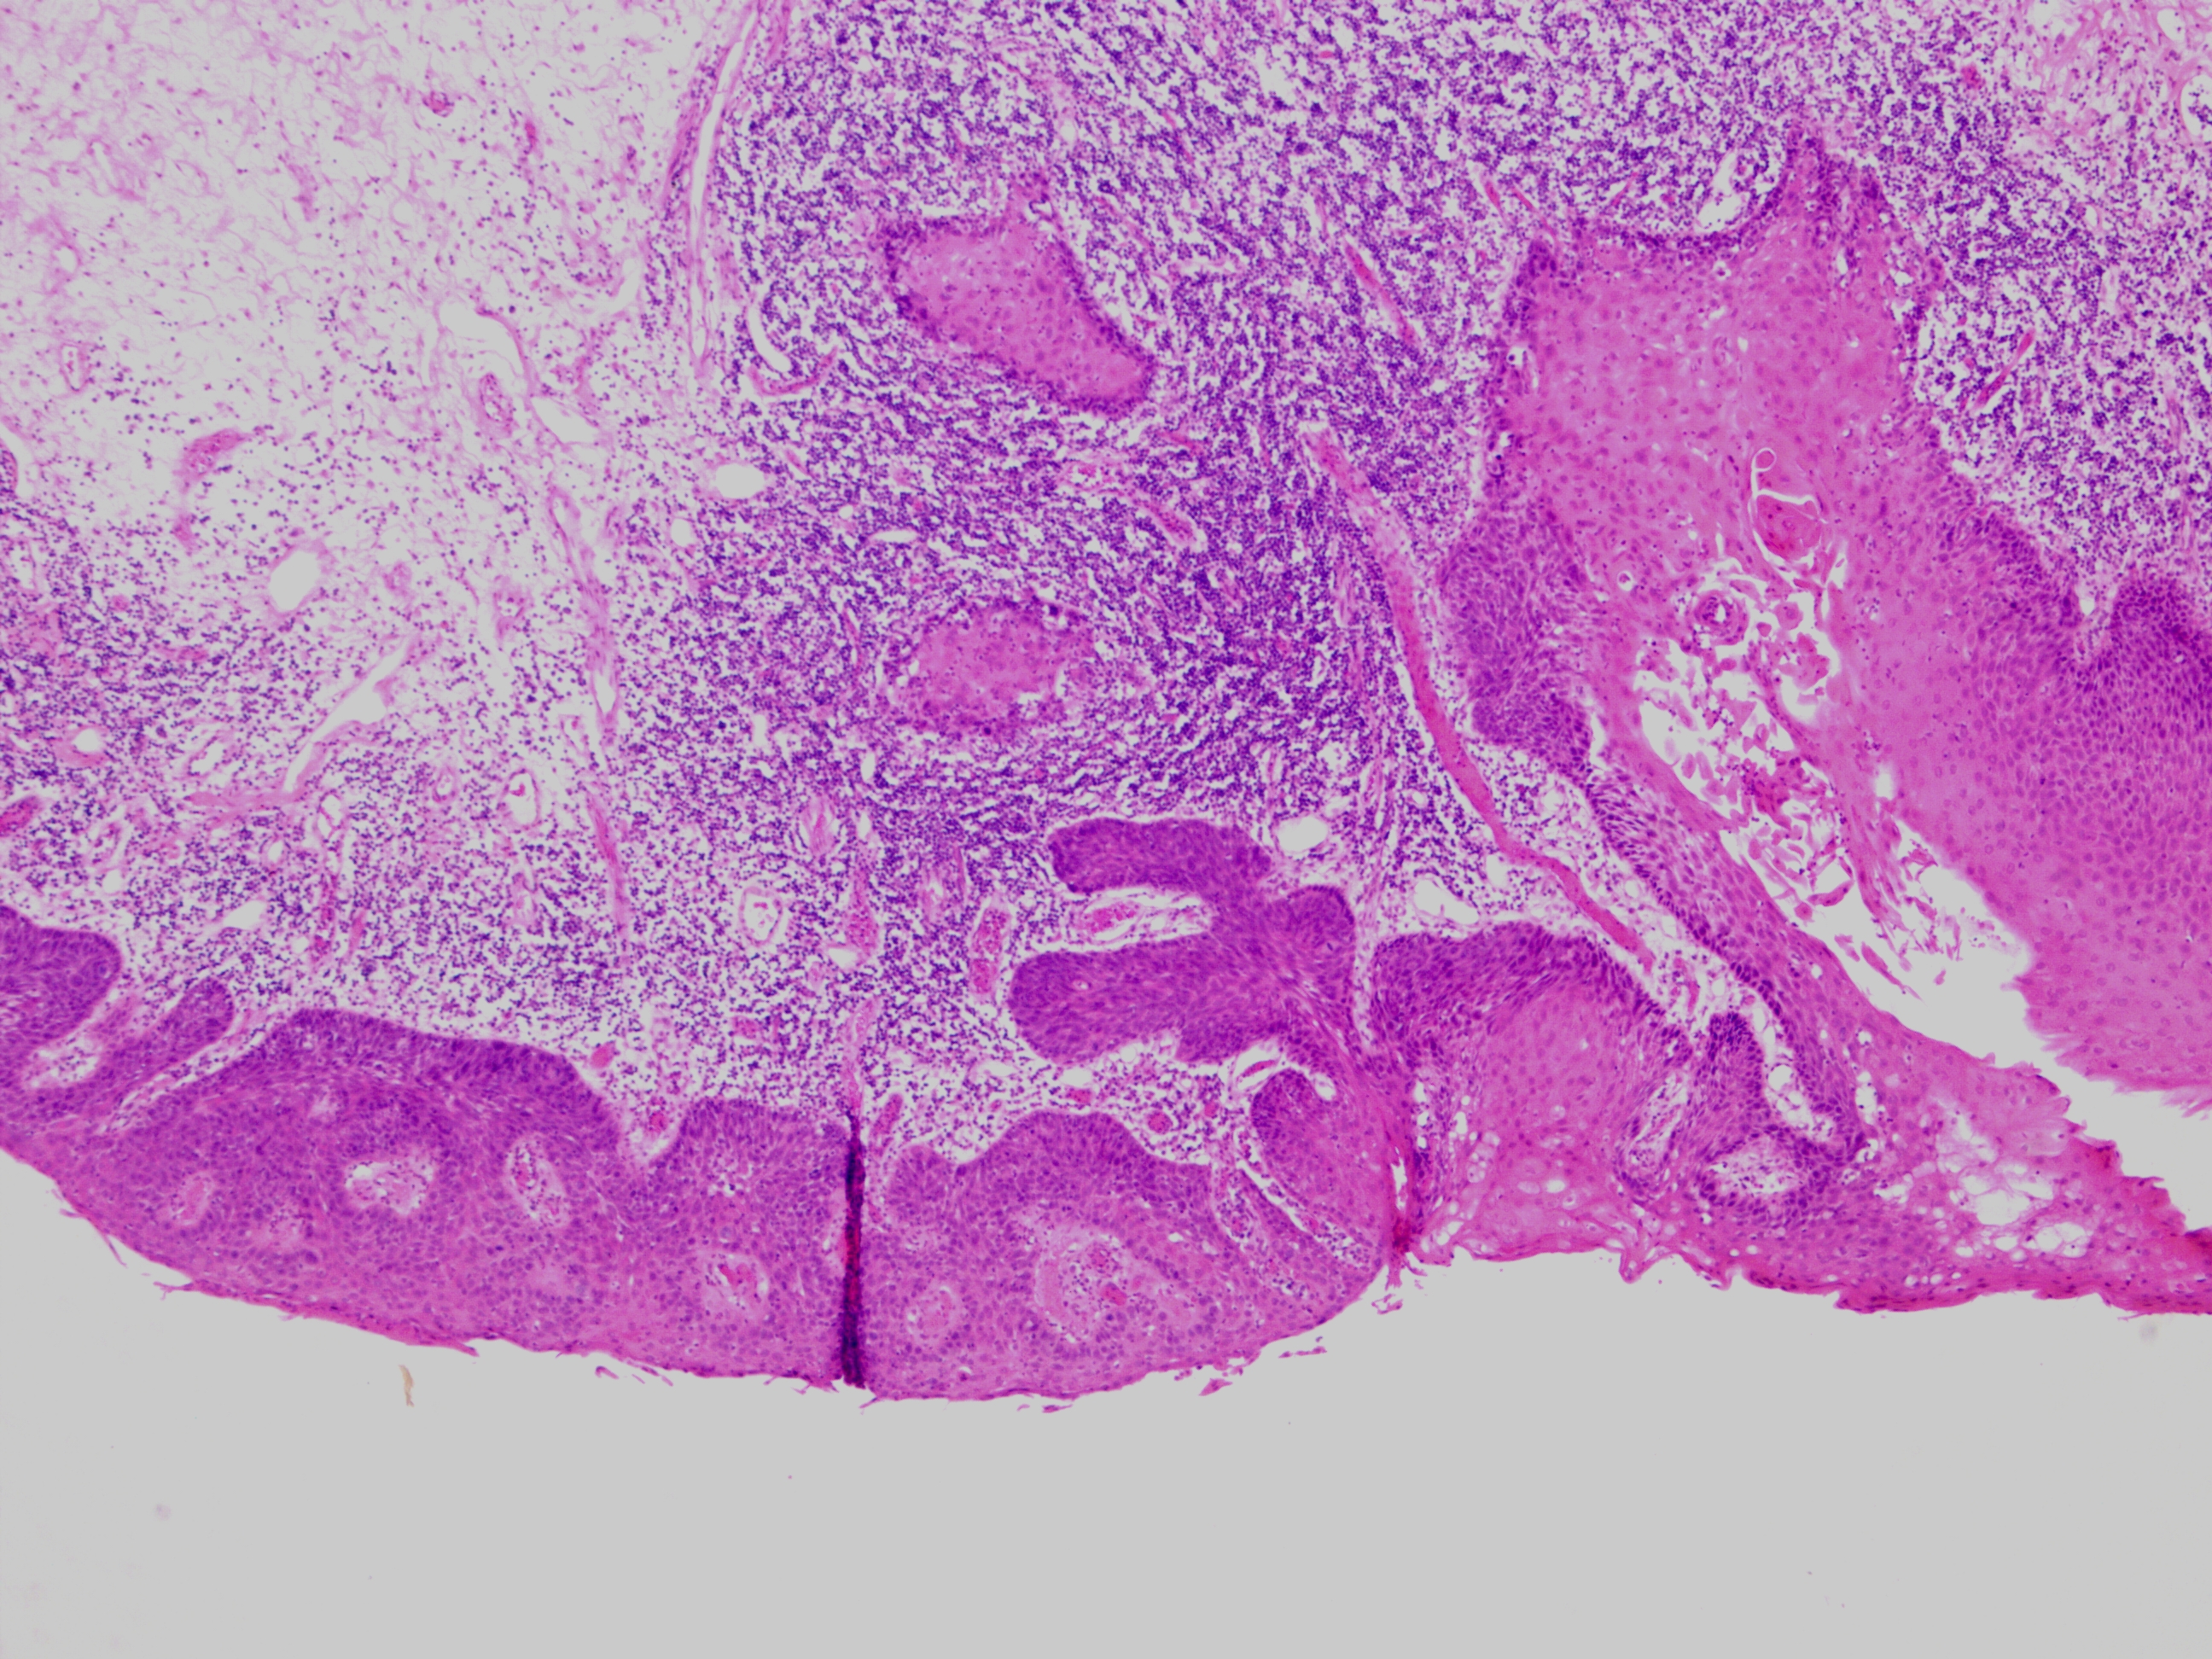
View 1: 4× objective.
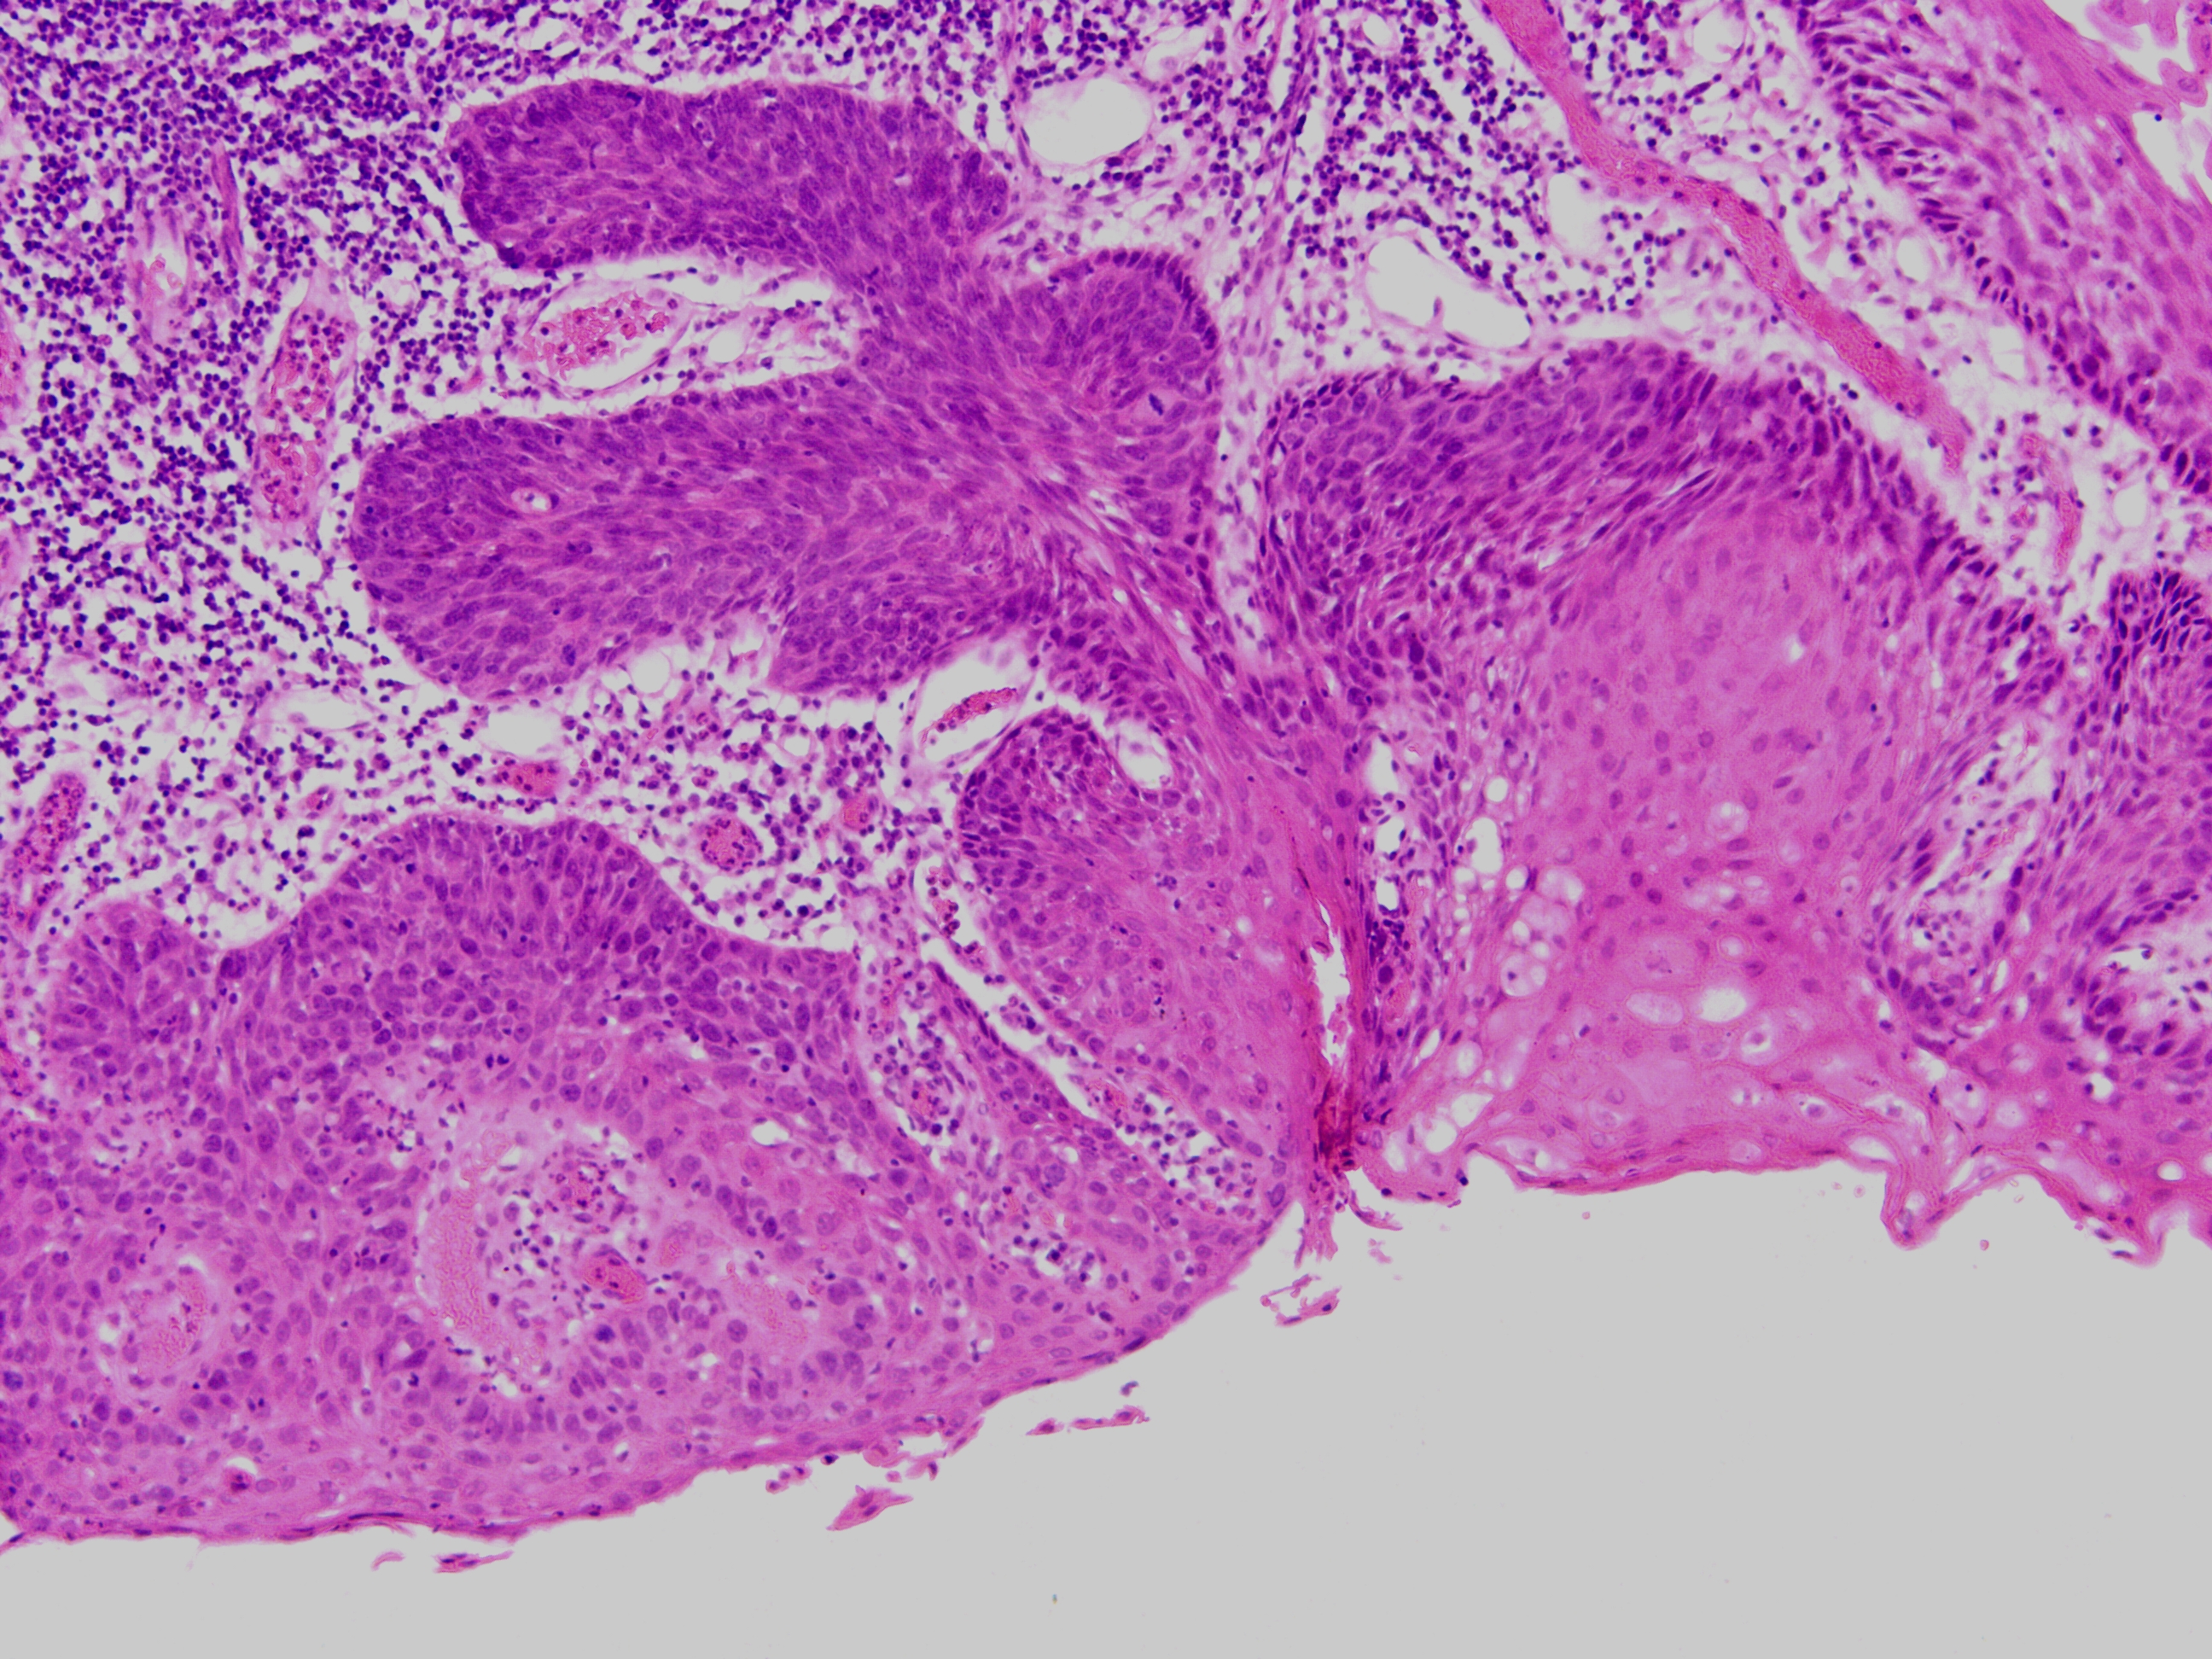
View 2: 10× objective.
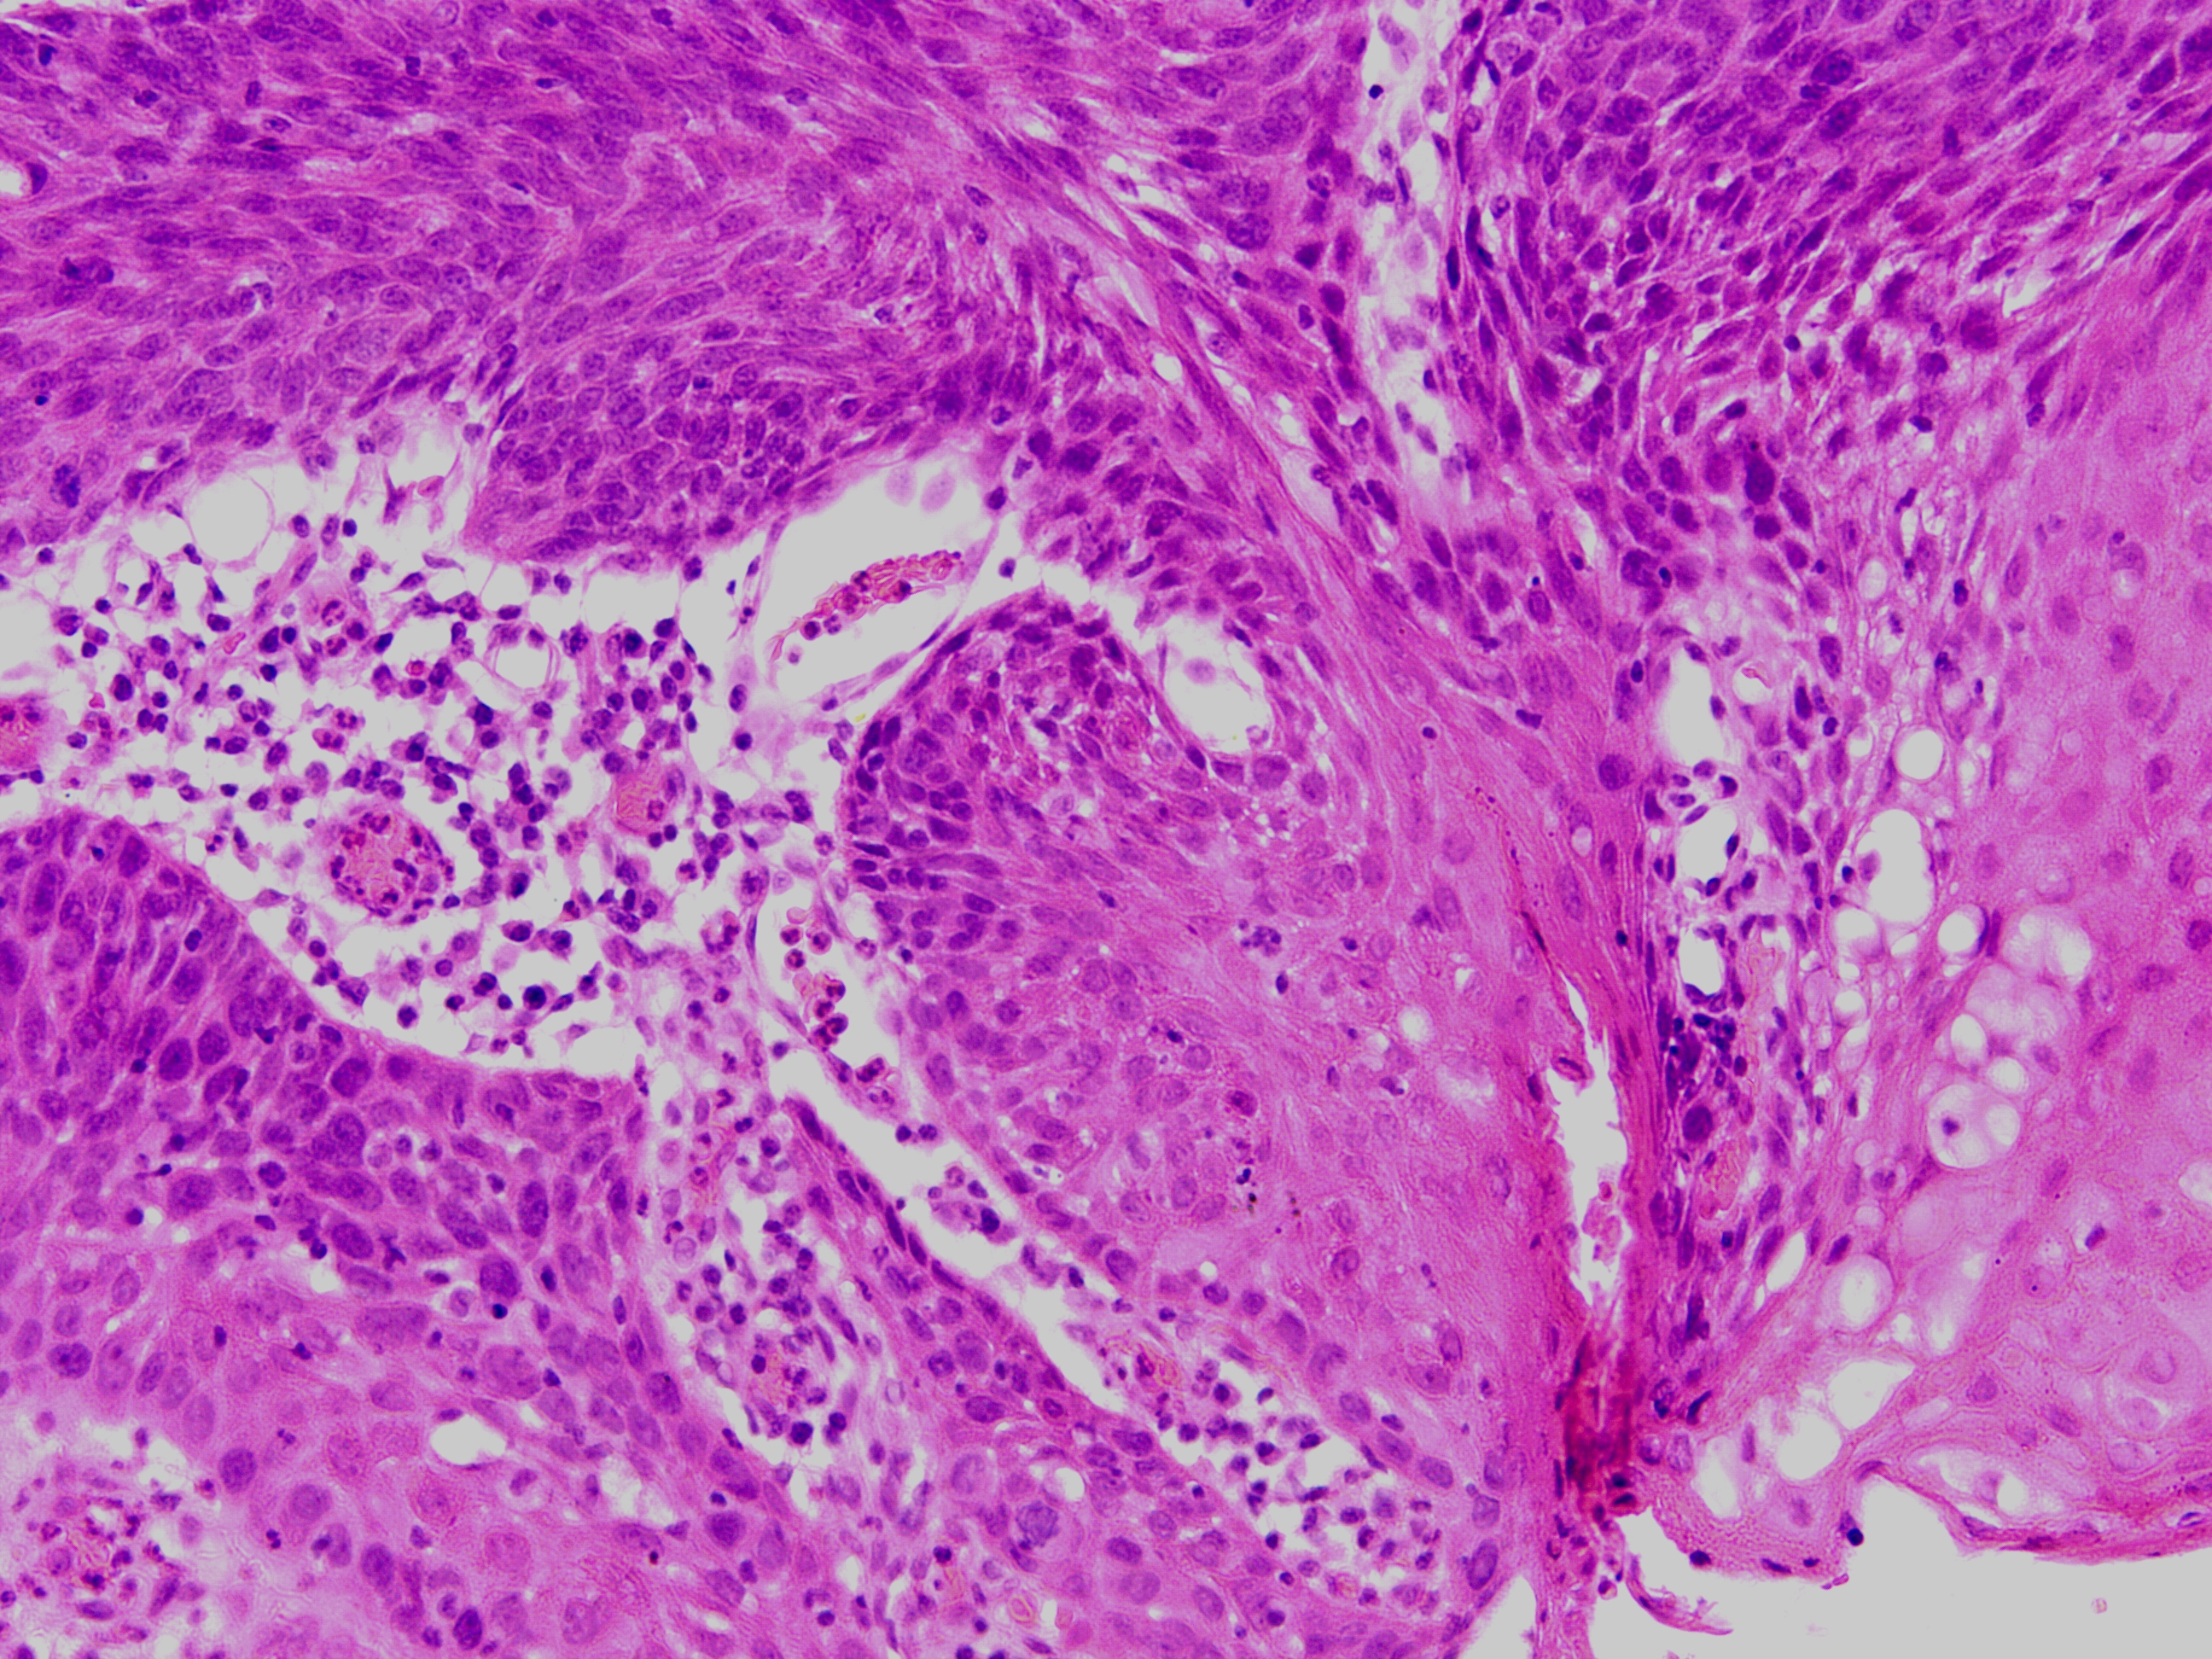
View 3: 20× objective.
H&E-stained tissue from a patient who had surgery for a lesion of the gingiva or jaw. The photos show the tumor.
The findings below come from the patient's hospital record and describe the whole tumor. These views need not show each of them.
The tumor was diagnosed as moderately differentiated squamous cell carcinoma (G2). No evidence of vascular invasion, perineural invasion (PNI) or metastasis to head and neck lymph nodes is recorded. The surgical margin was recorded as negative.